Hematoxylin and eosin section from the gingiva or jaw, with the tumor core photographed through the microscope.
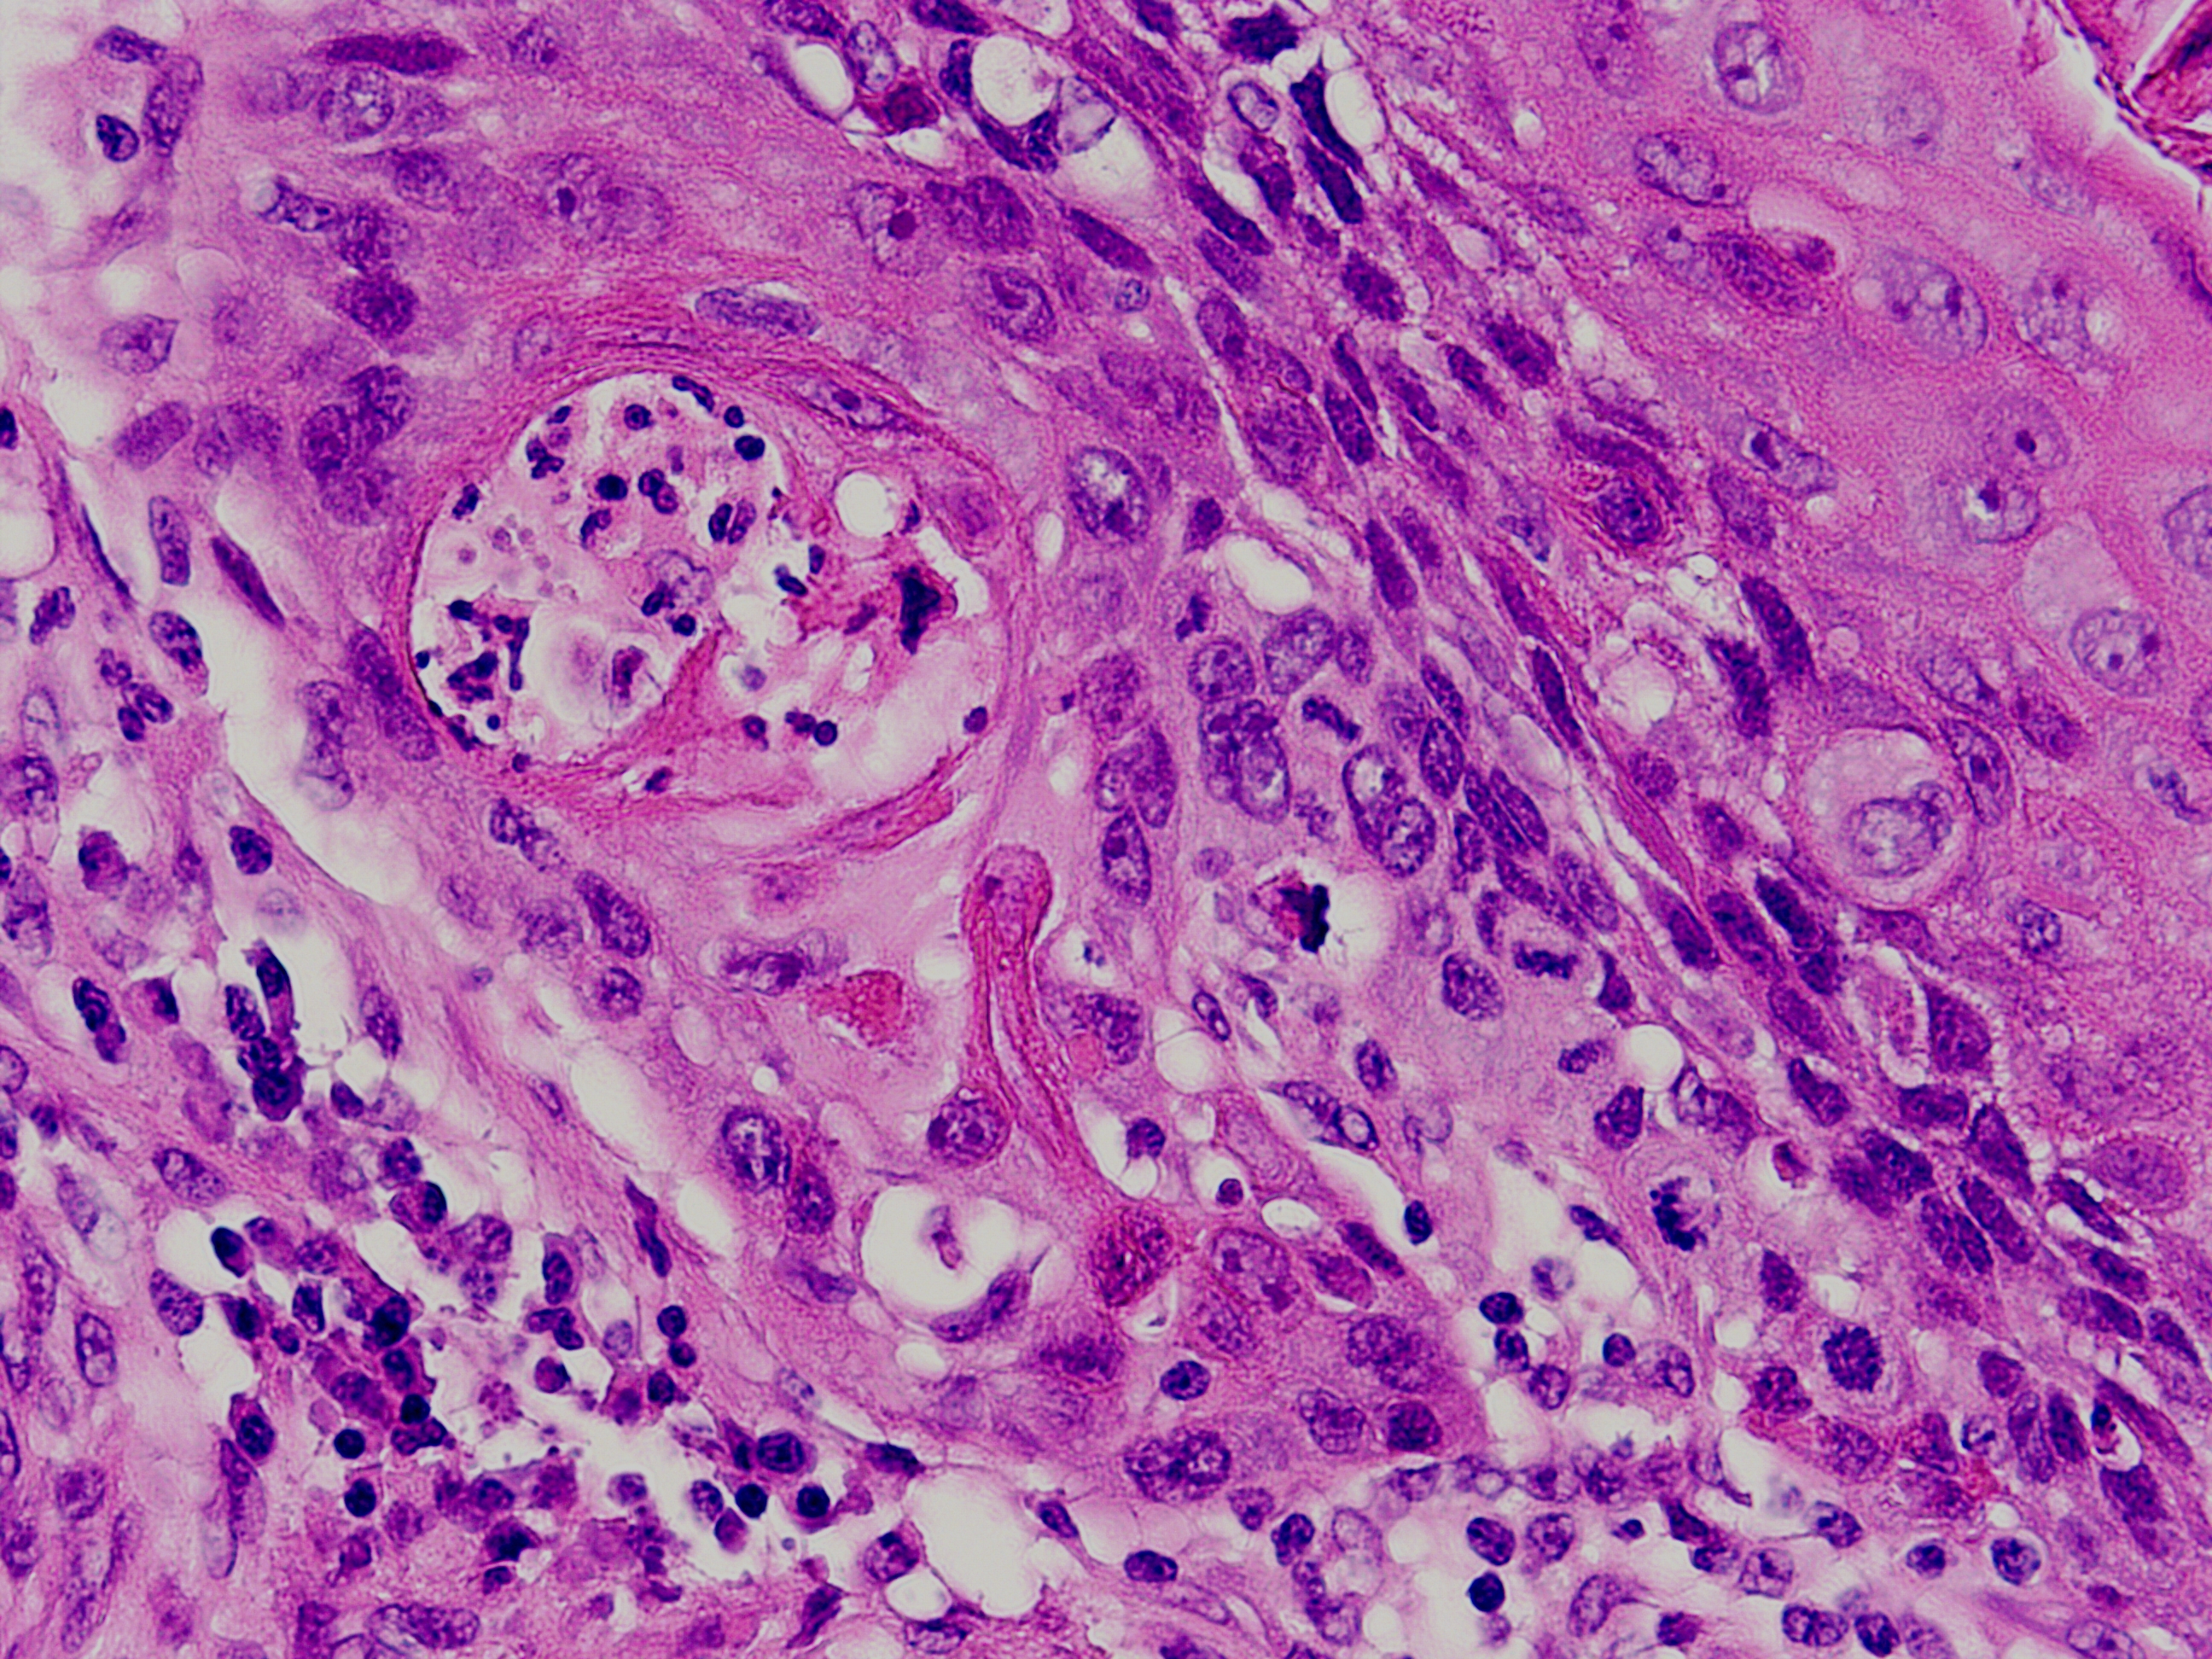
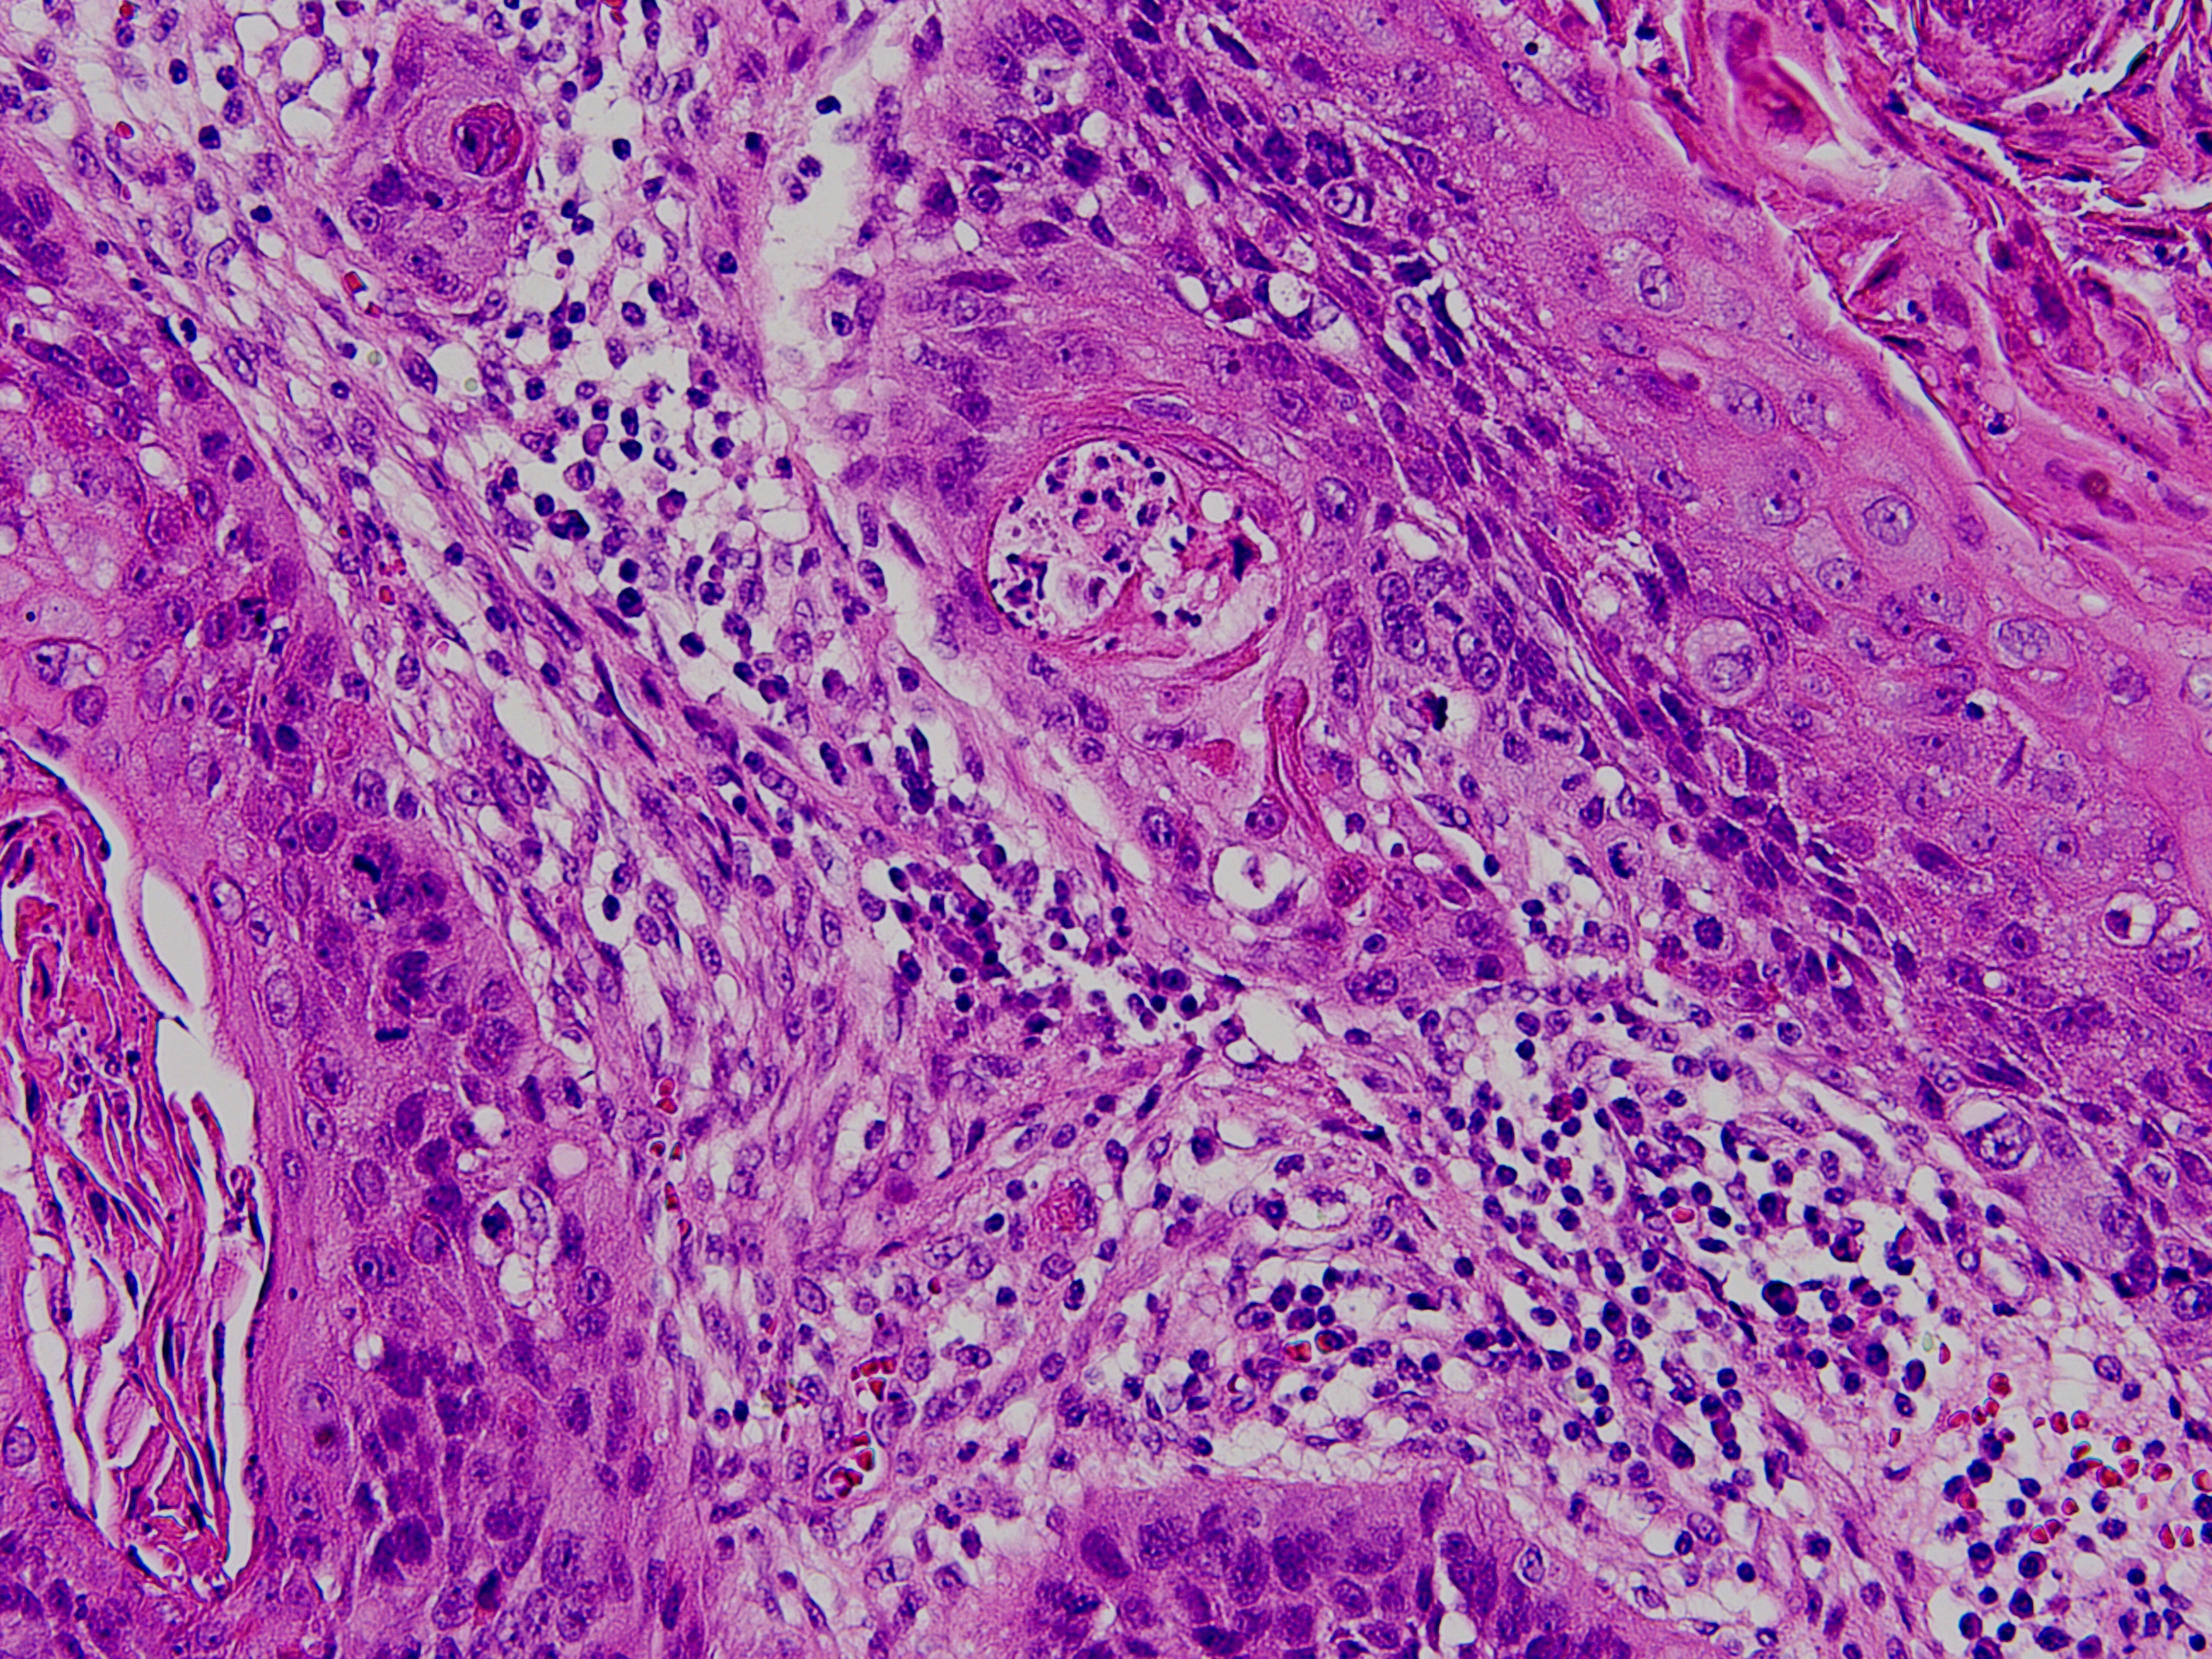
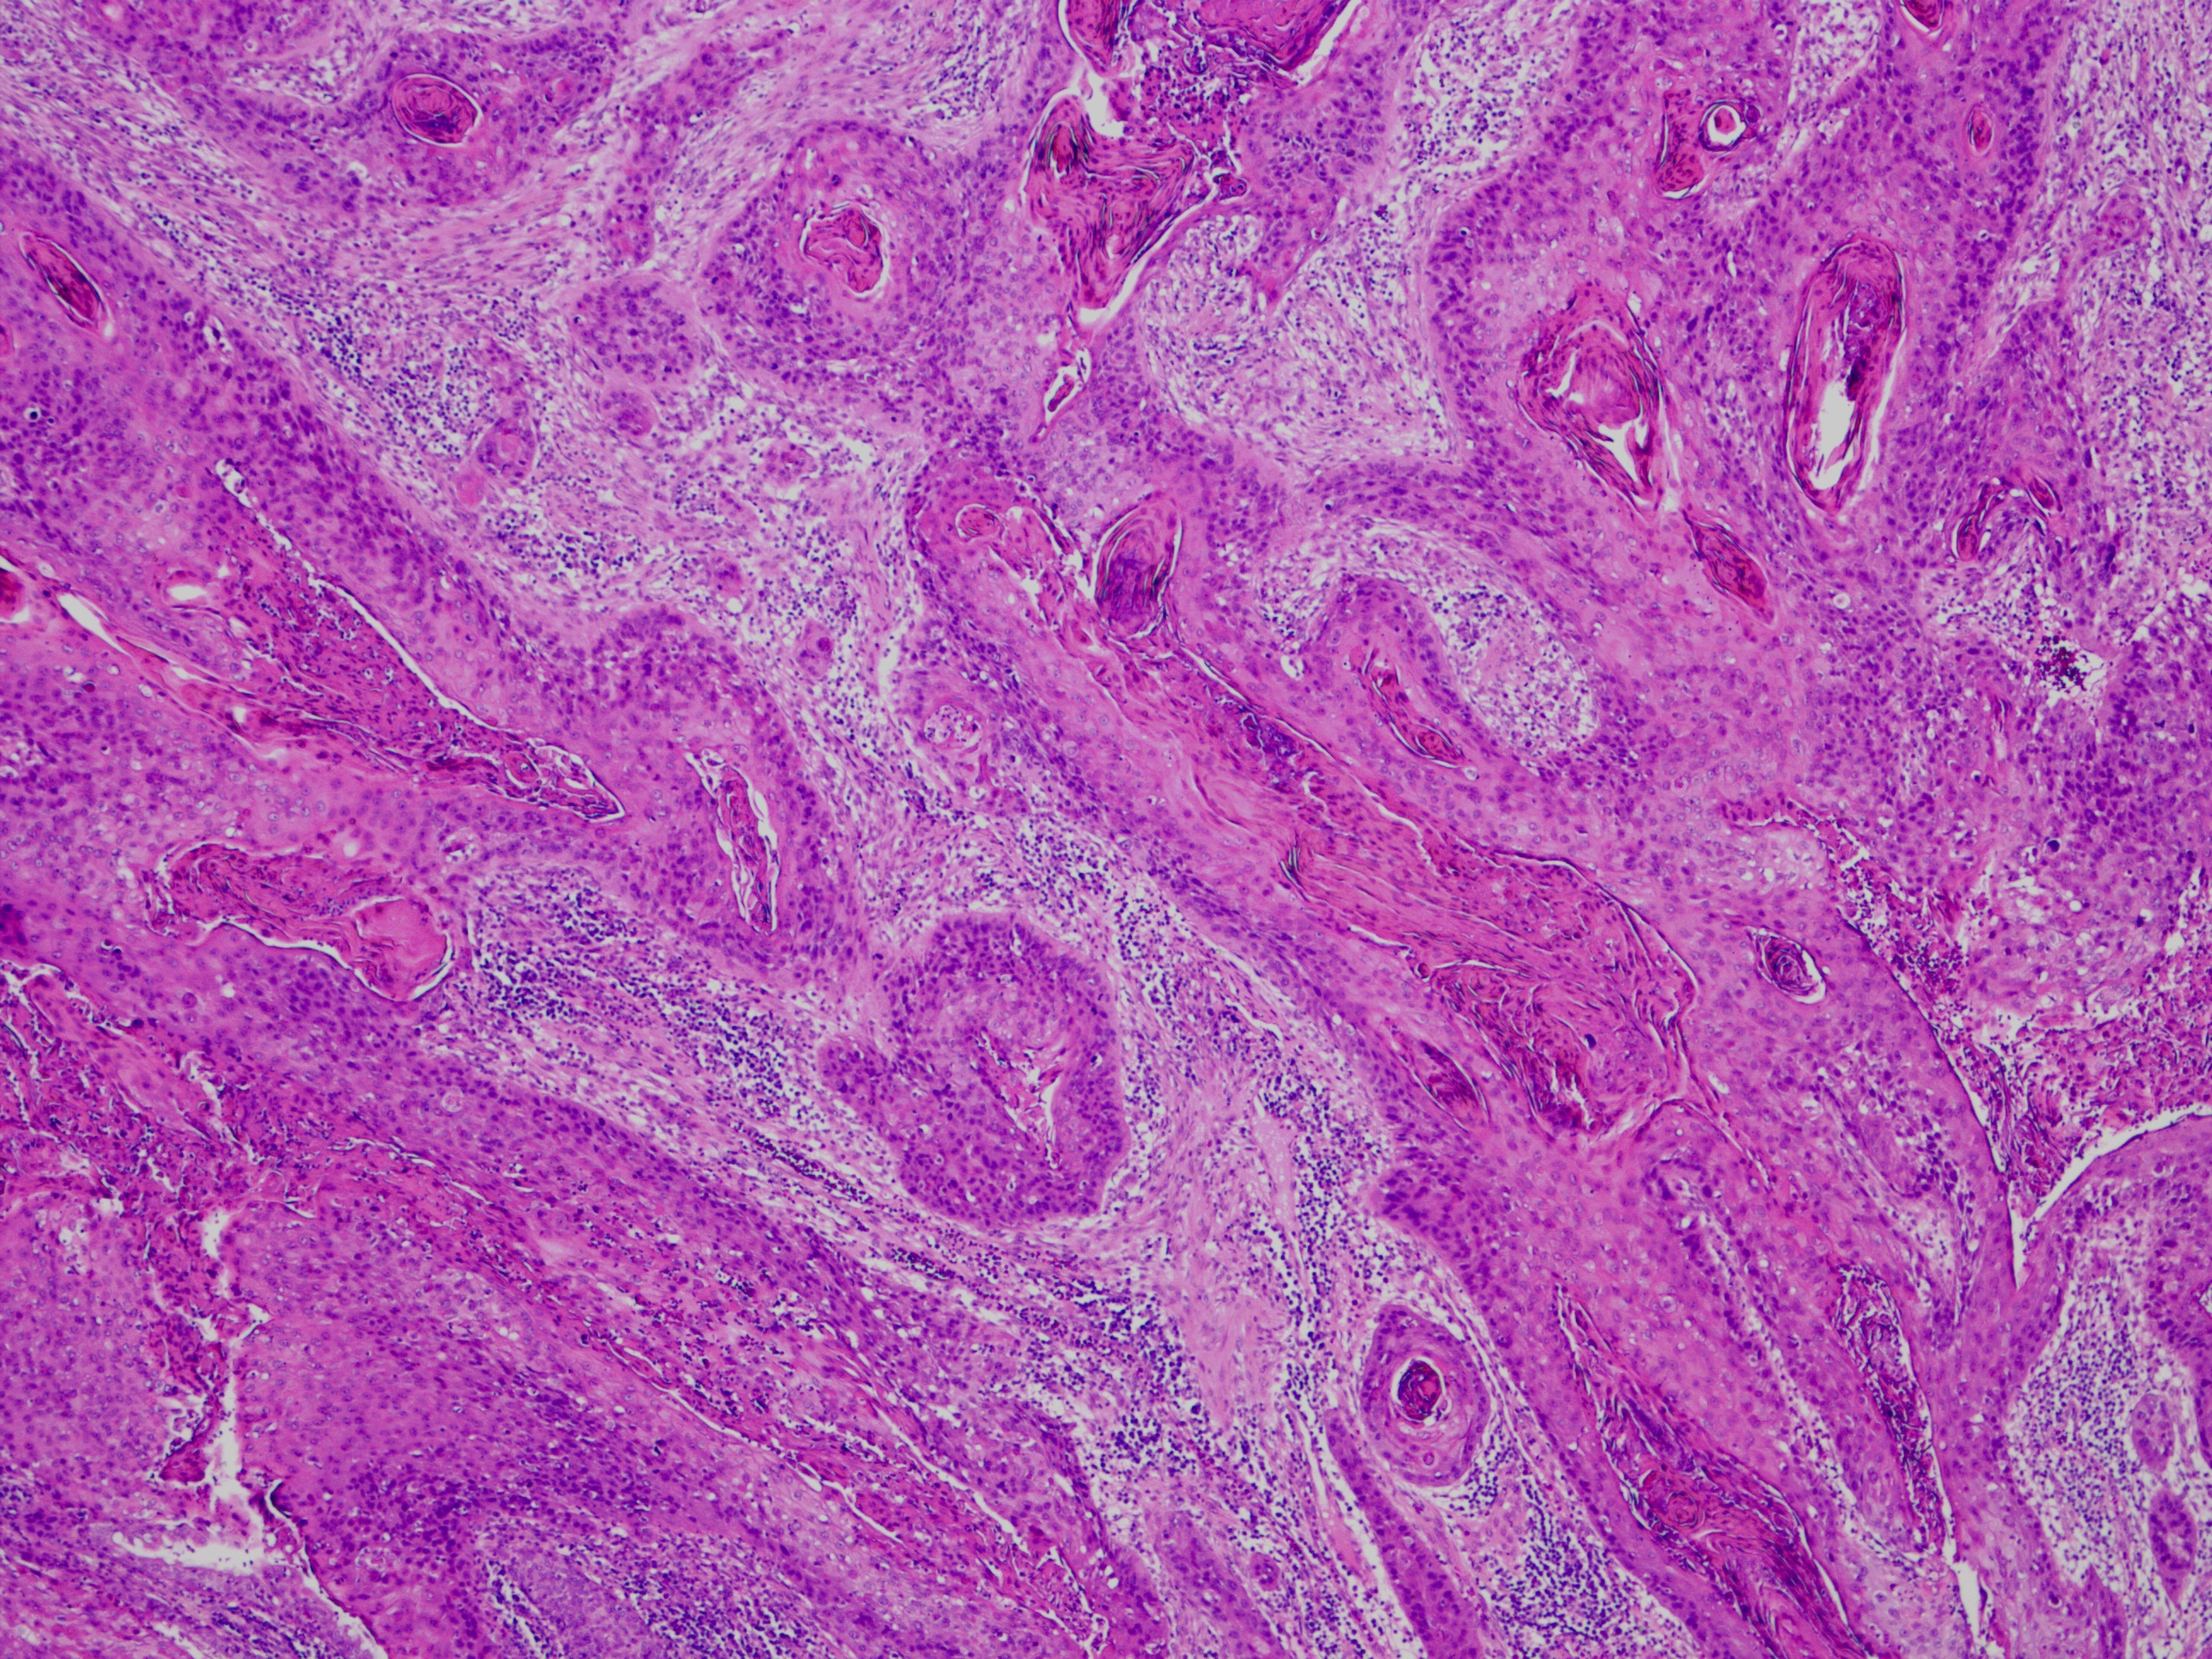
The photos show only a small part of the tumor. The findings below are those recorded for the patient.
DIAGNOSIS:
Squamous cell carcinoma, moderately differentiated.
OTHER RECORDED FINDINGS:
There is no record of perineural invasion, vascular invasion or regional lymph node metastasis. The record gives the surgical margin as clear of tumor.